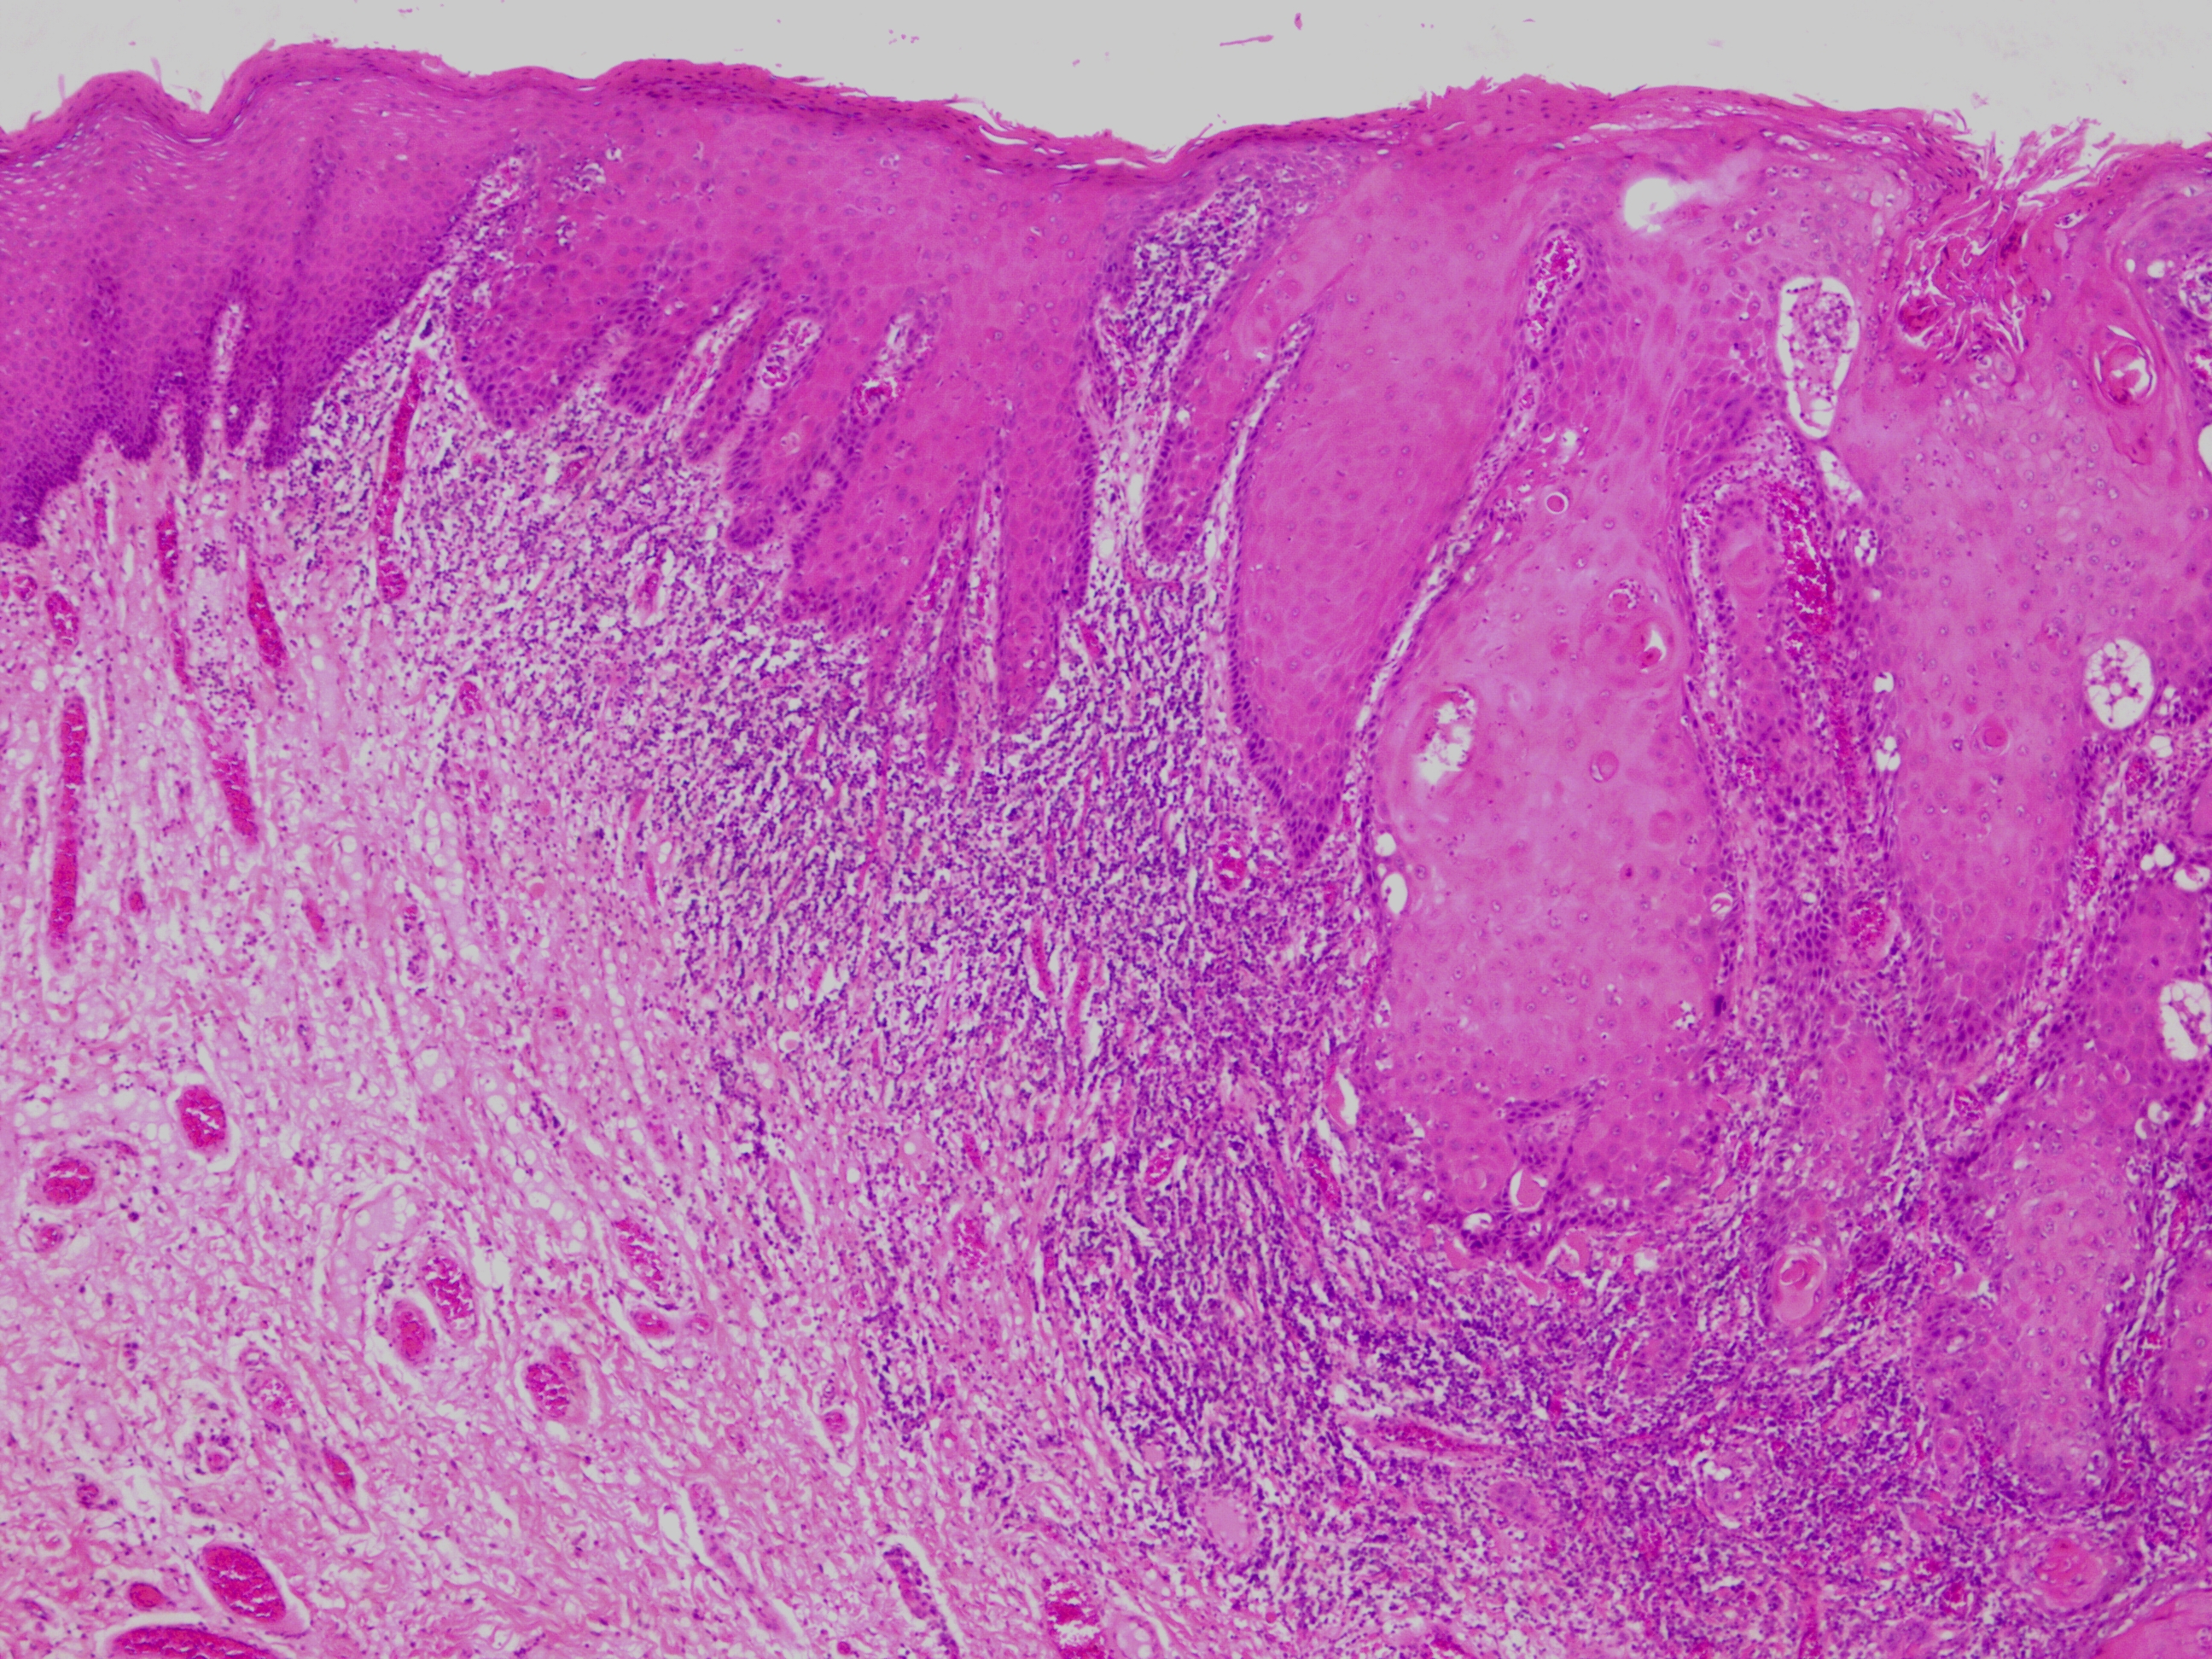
Image 1: H&E stain, 4x objective.
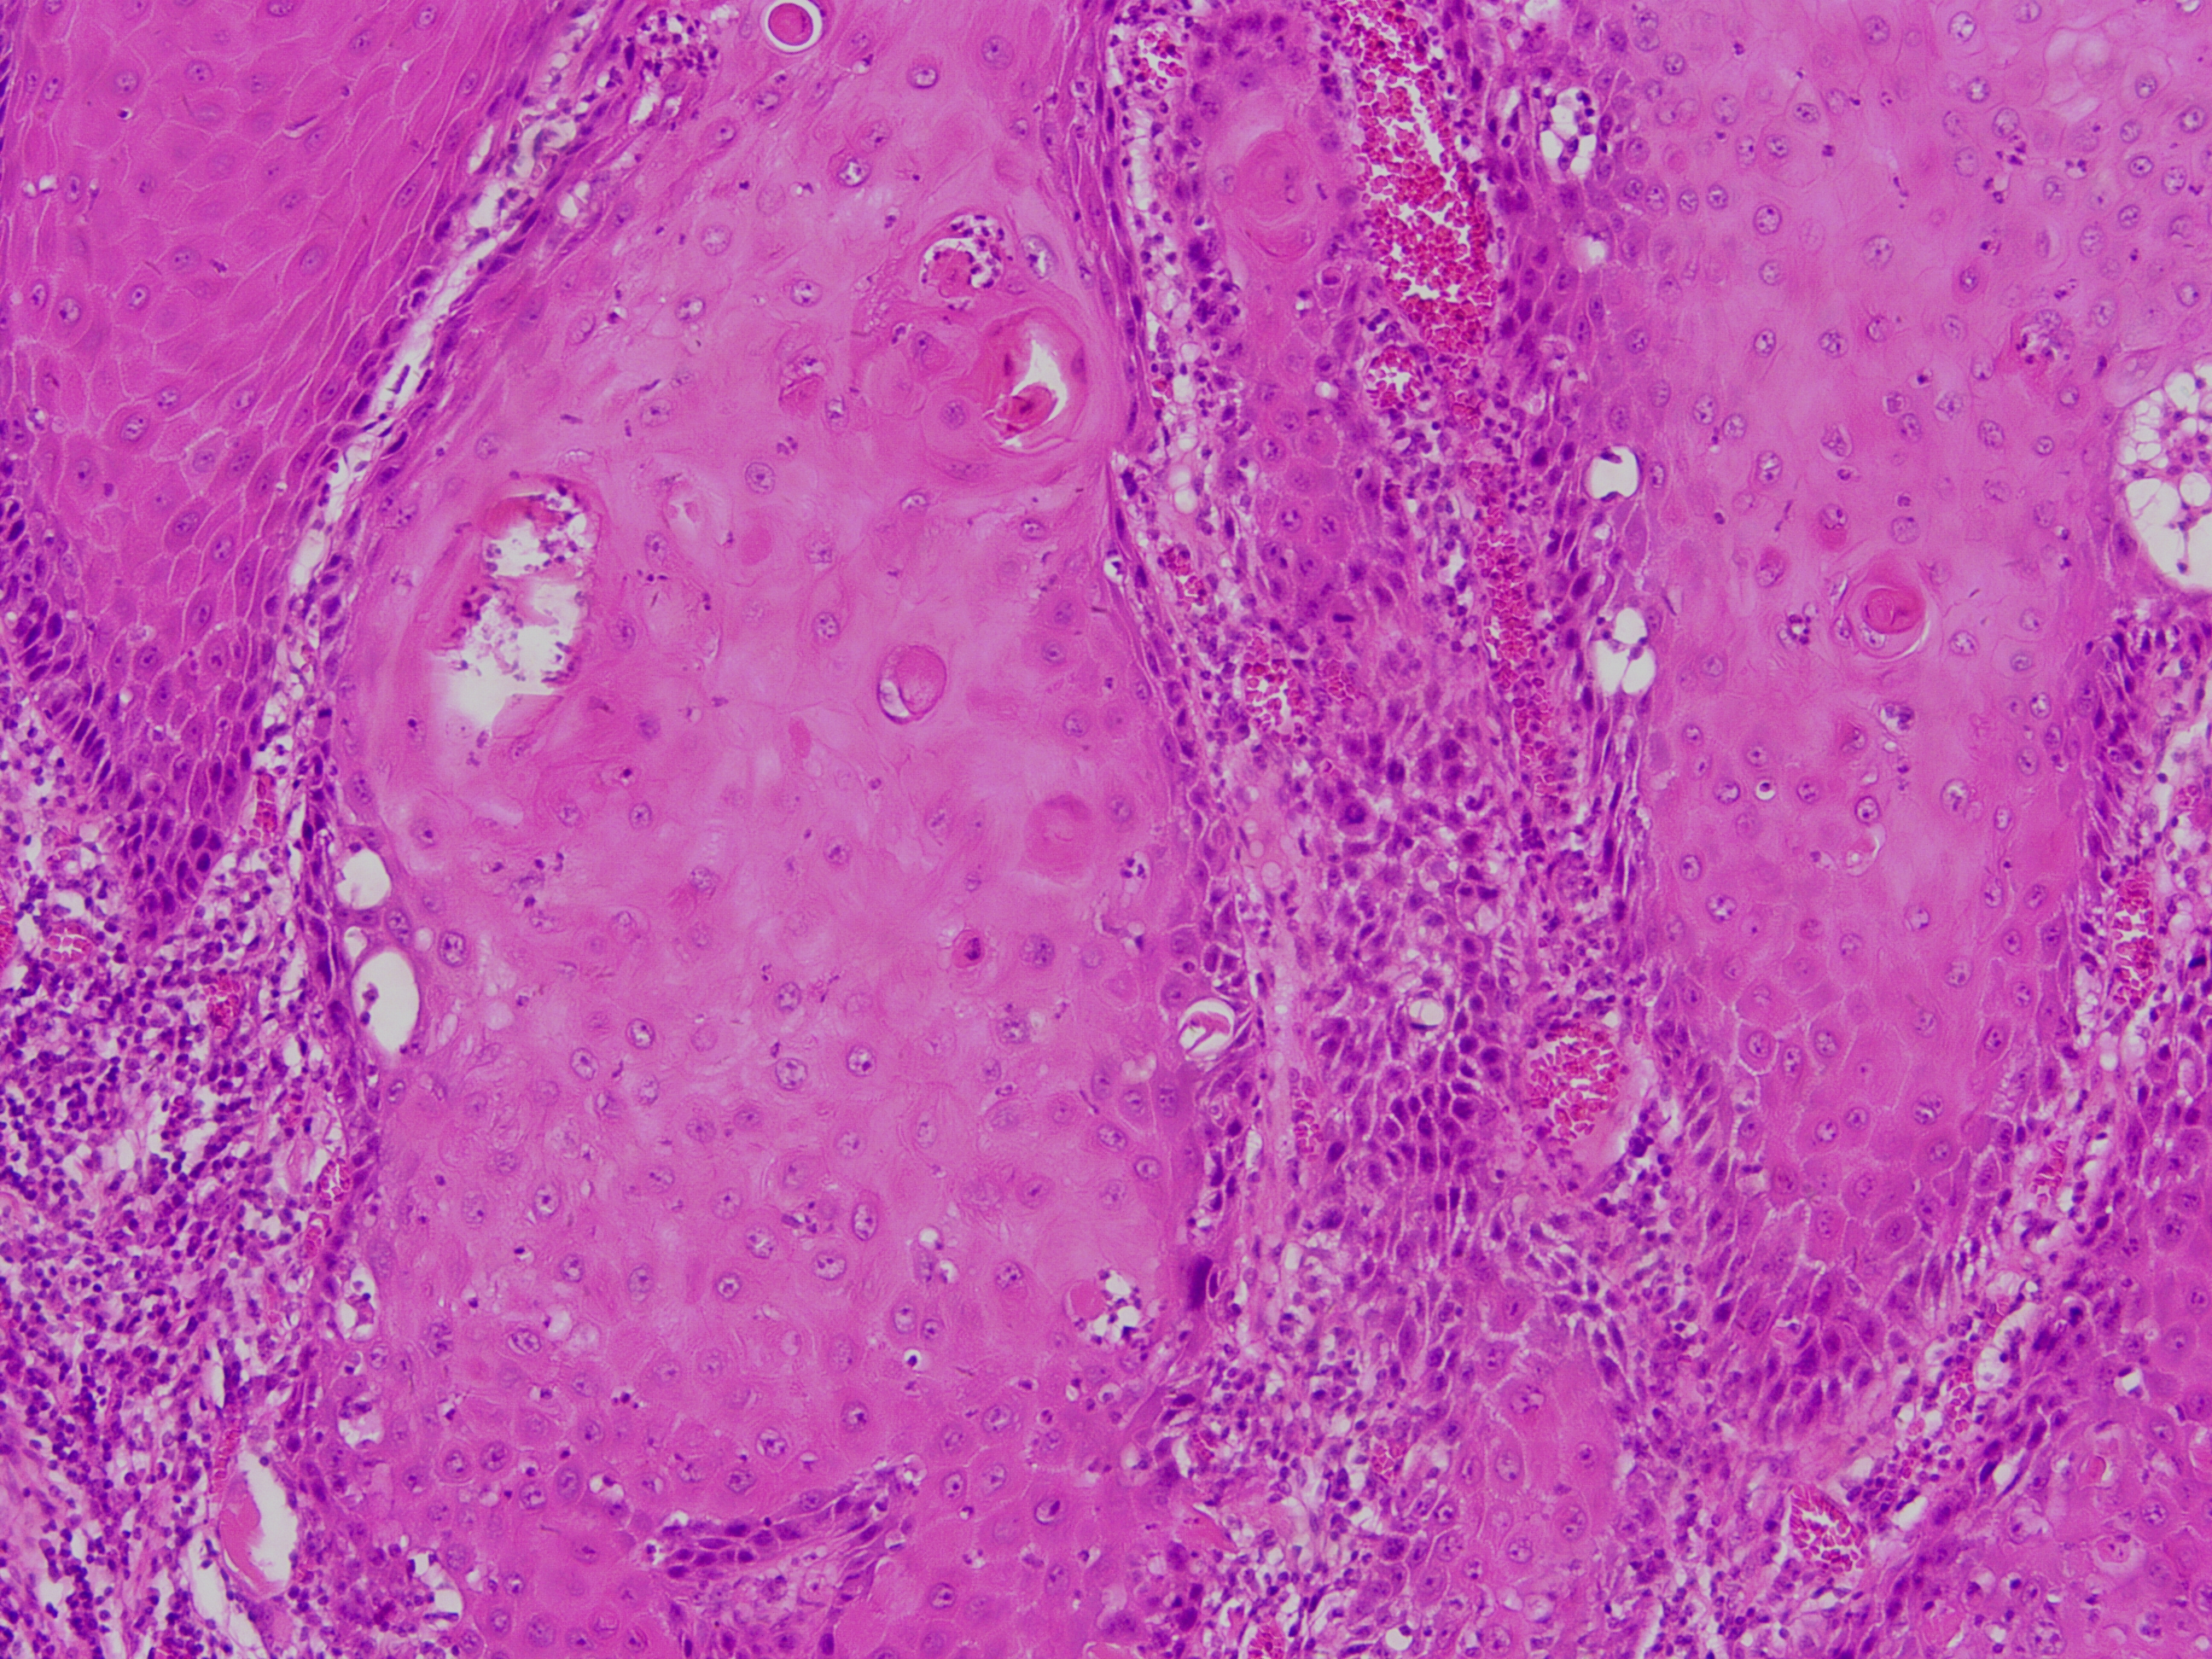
Image 2: H&E stain, 10x objective.
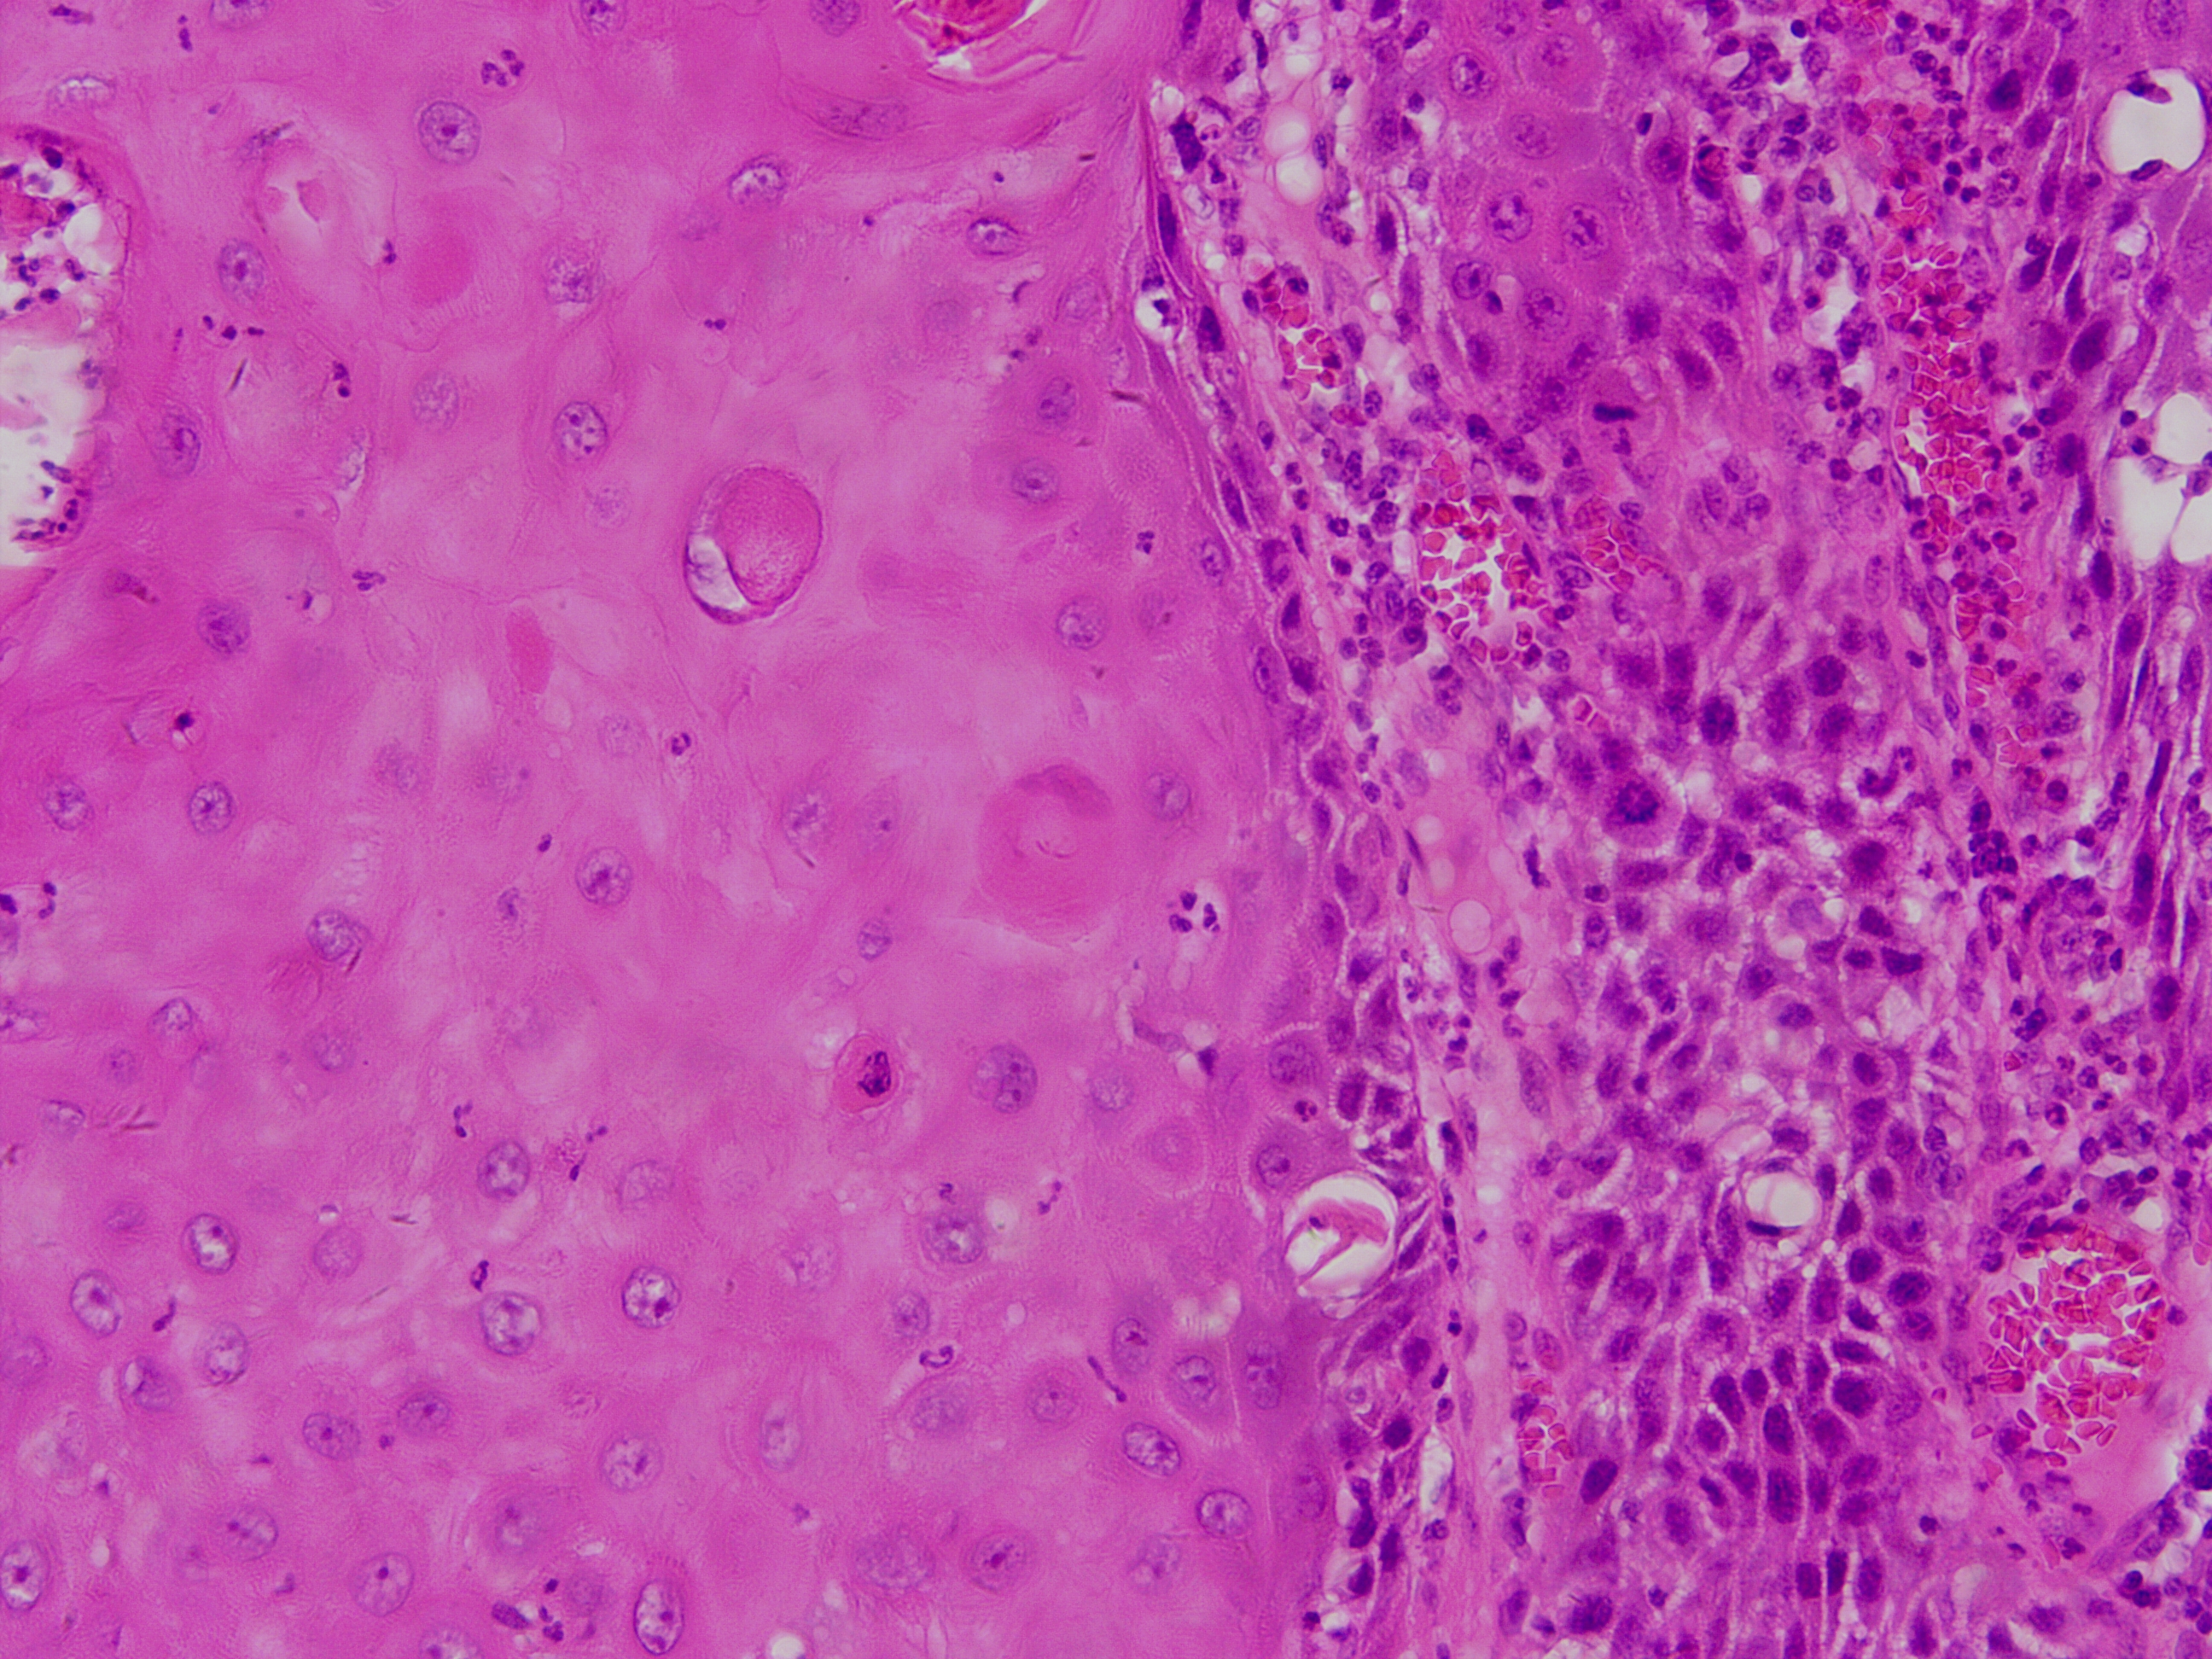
Image 3: H&E stain, 20x objective.
H&E section from the inner cheek showing the lesion.
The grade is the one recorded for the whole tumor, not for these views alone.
Diagnosis: oral squamous cell carcinoma
Tumor differentiation: well differentiated